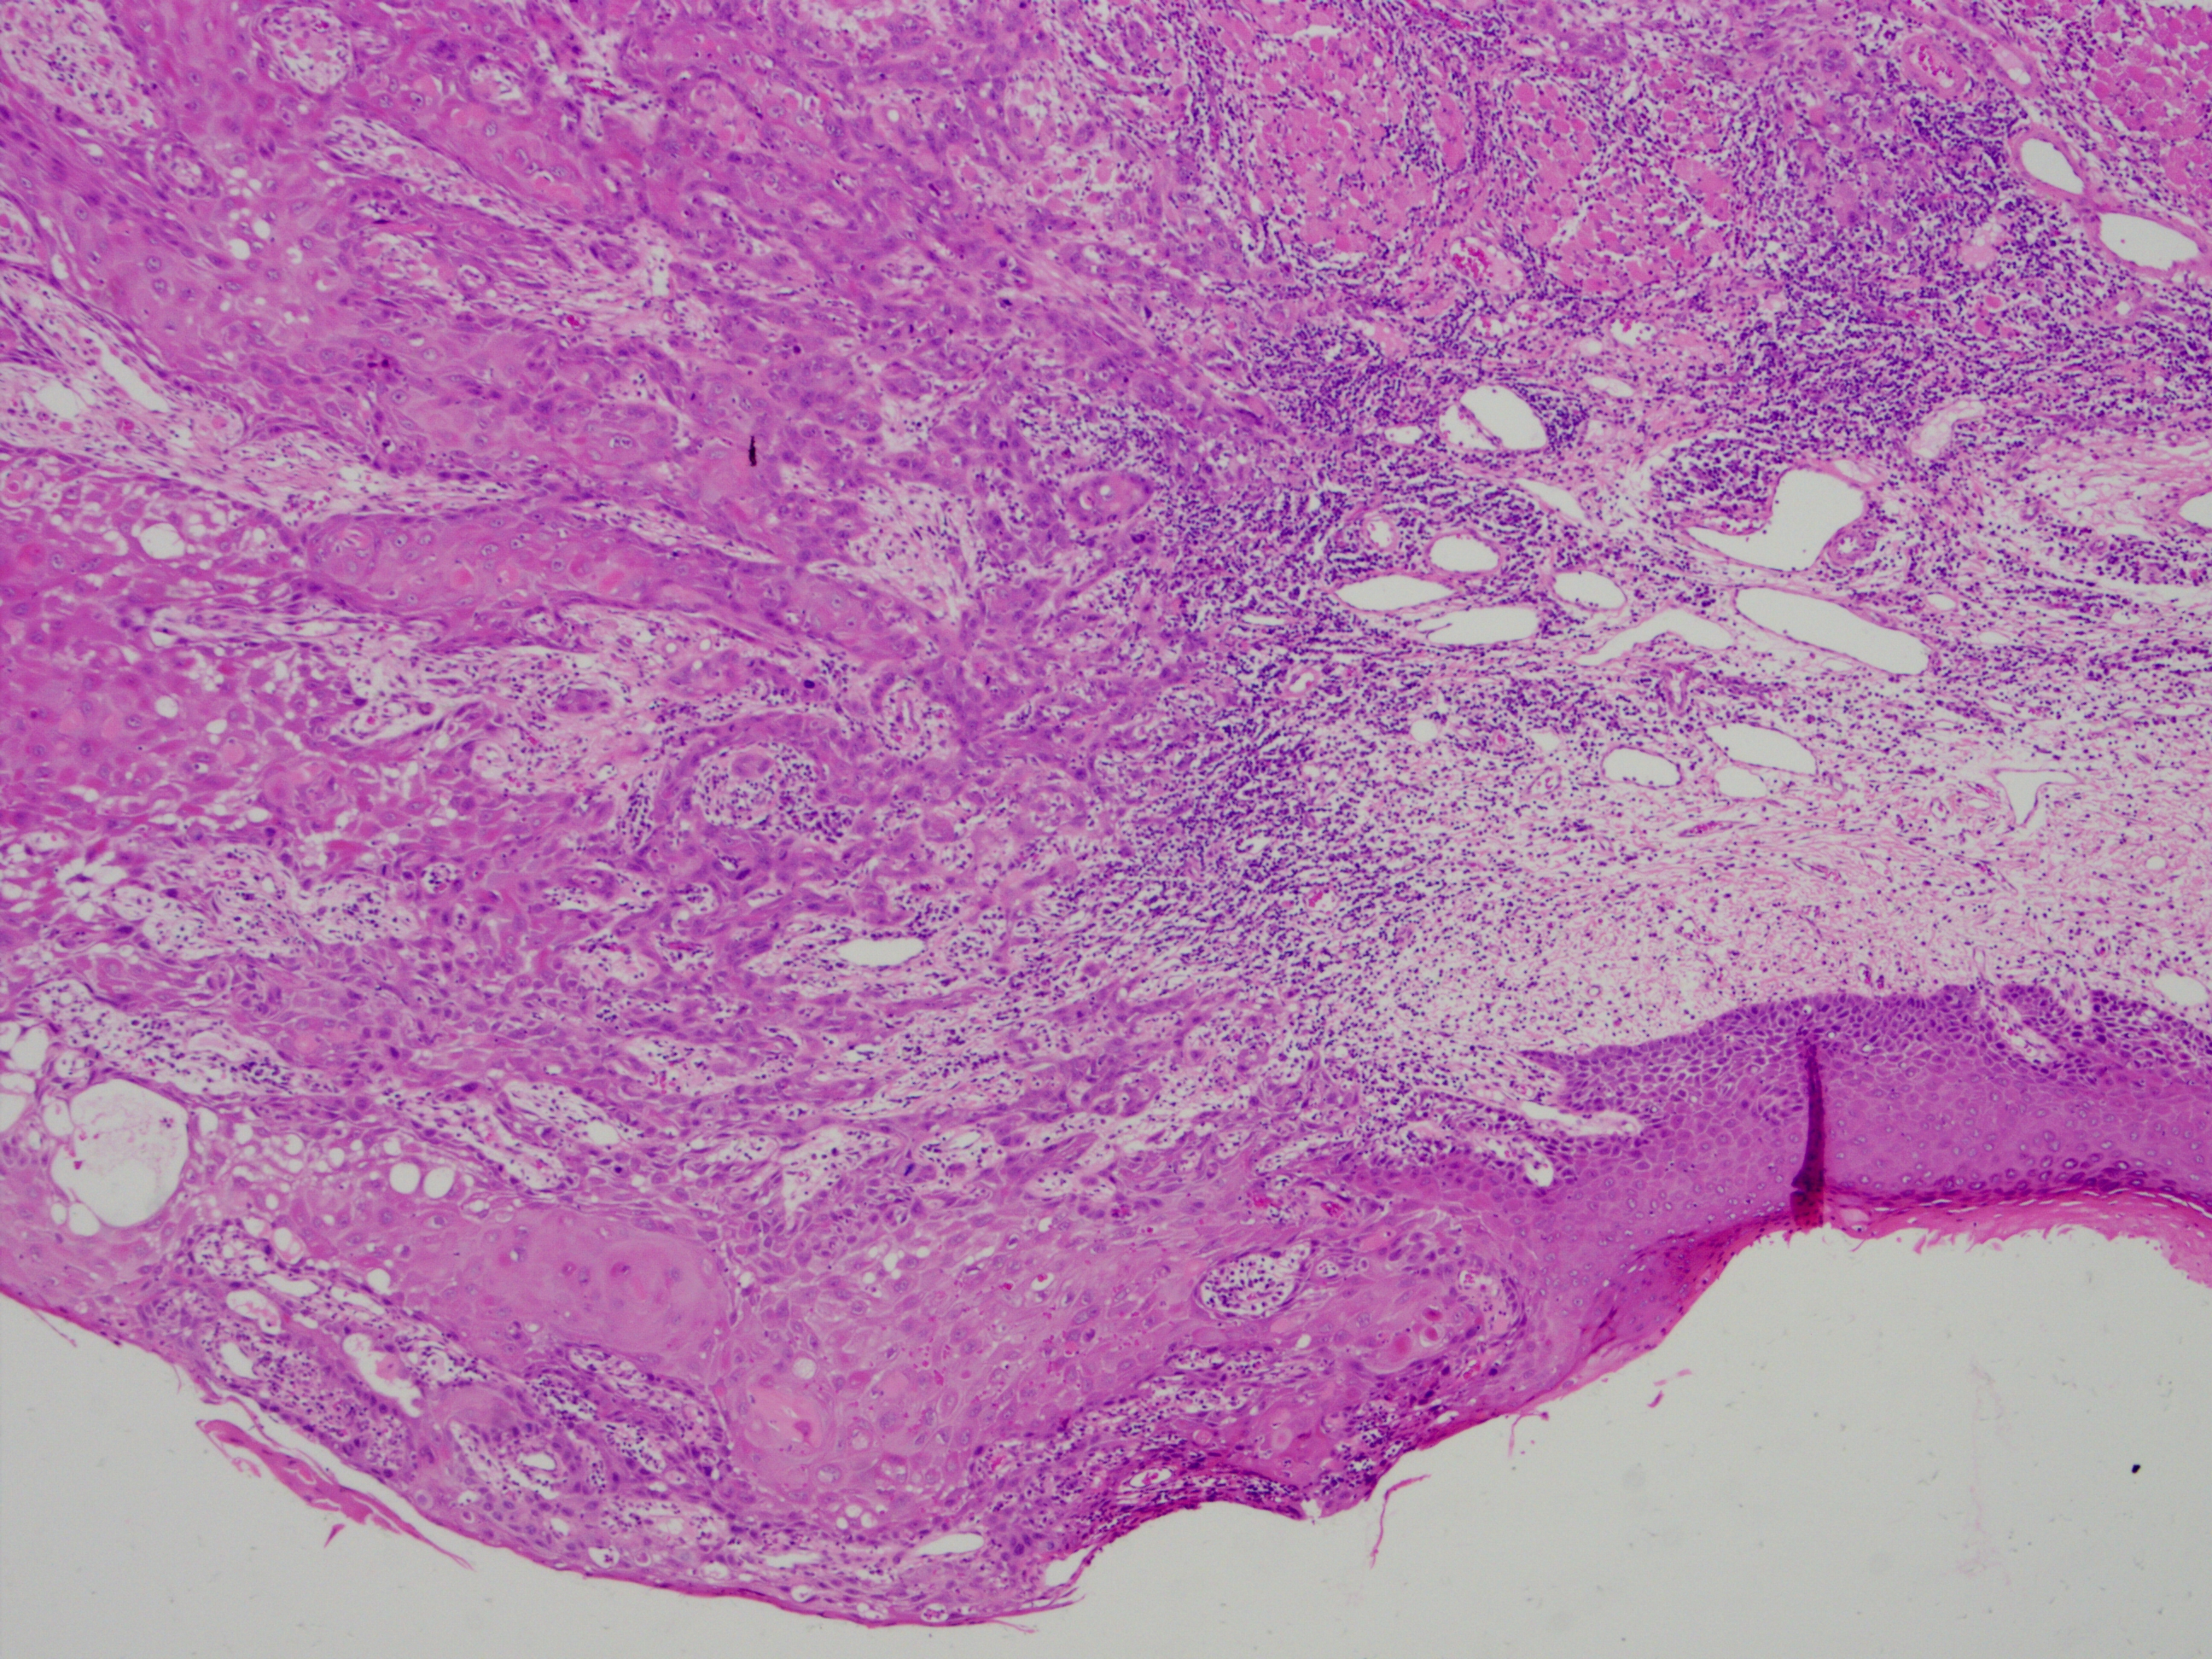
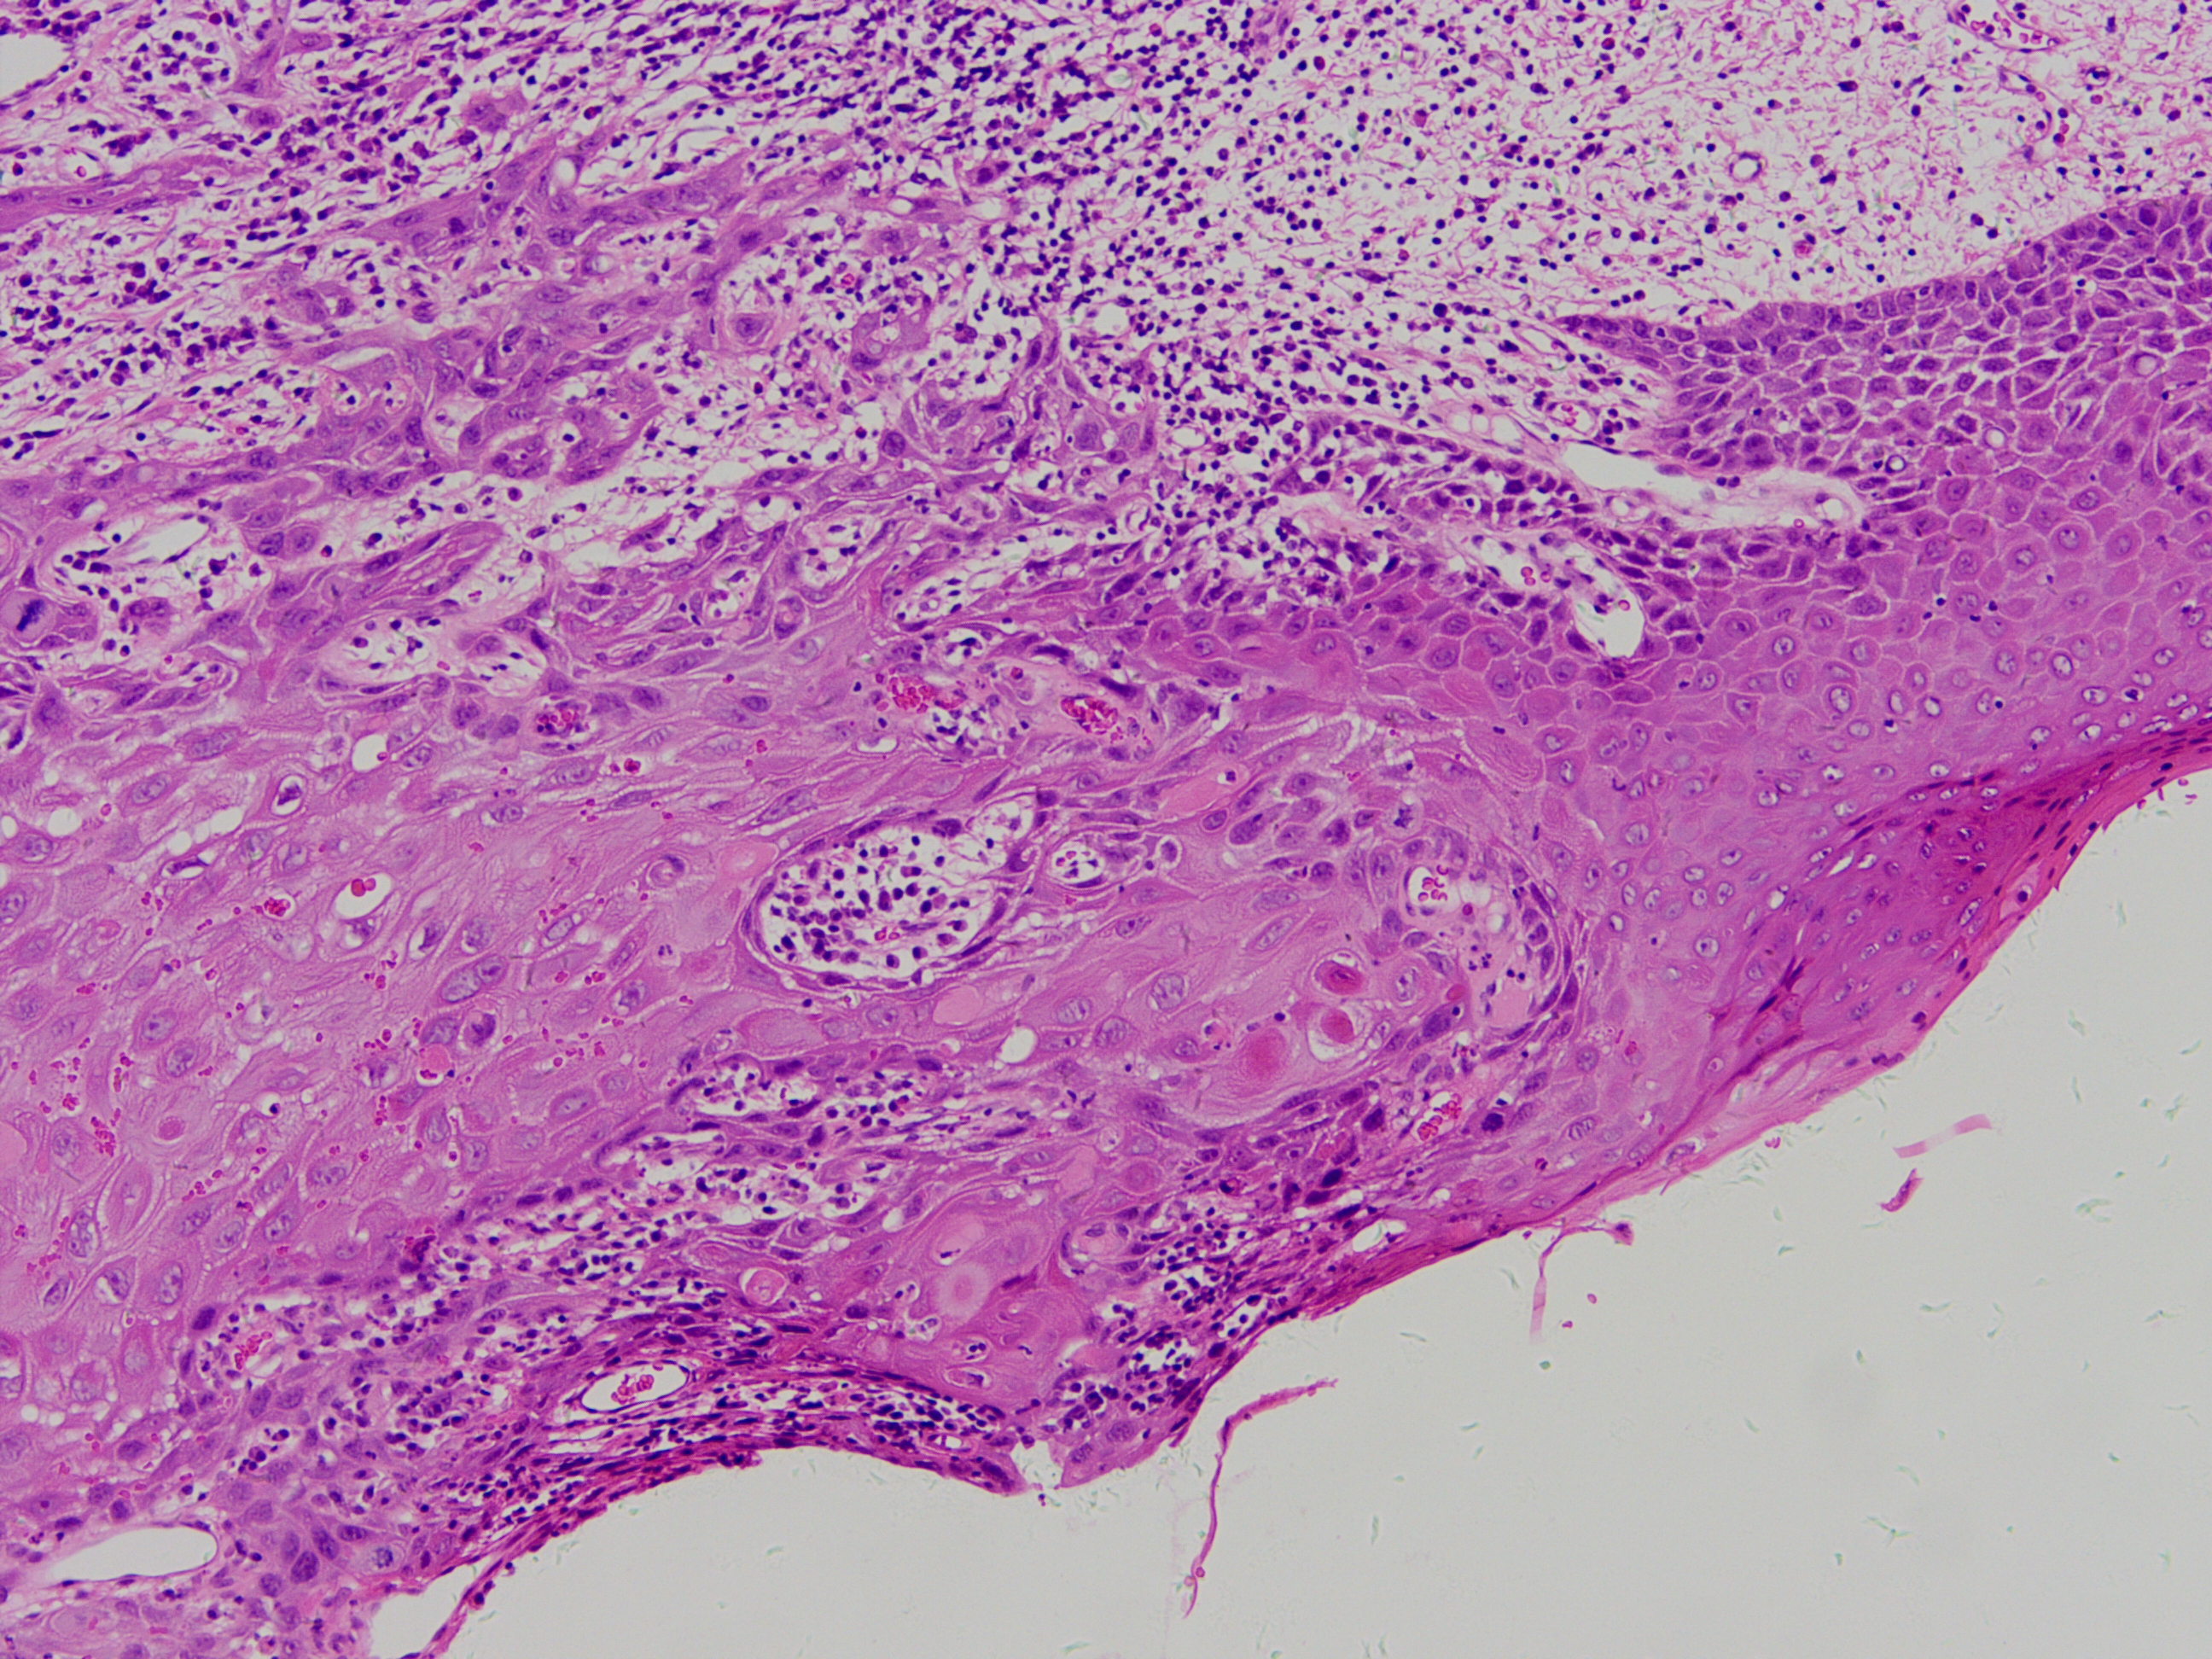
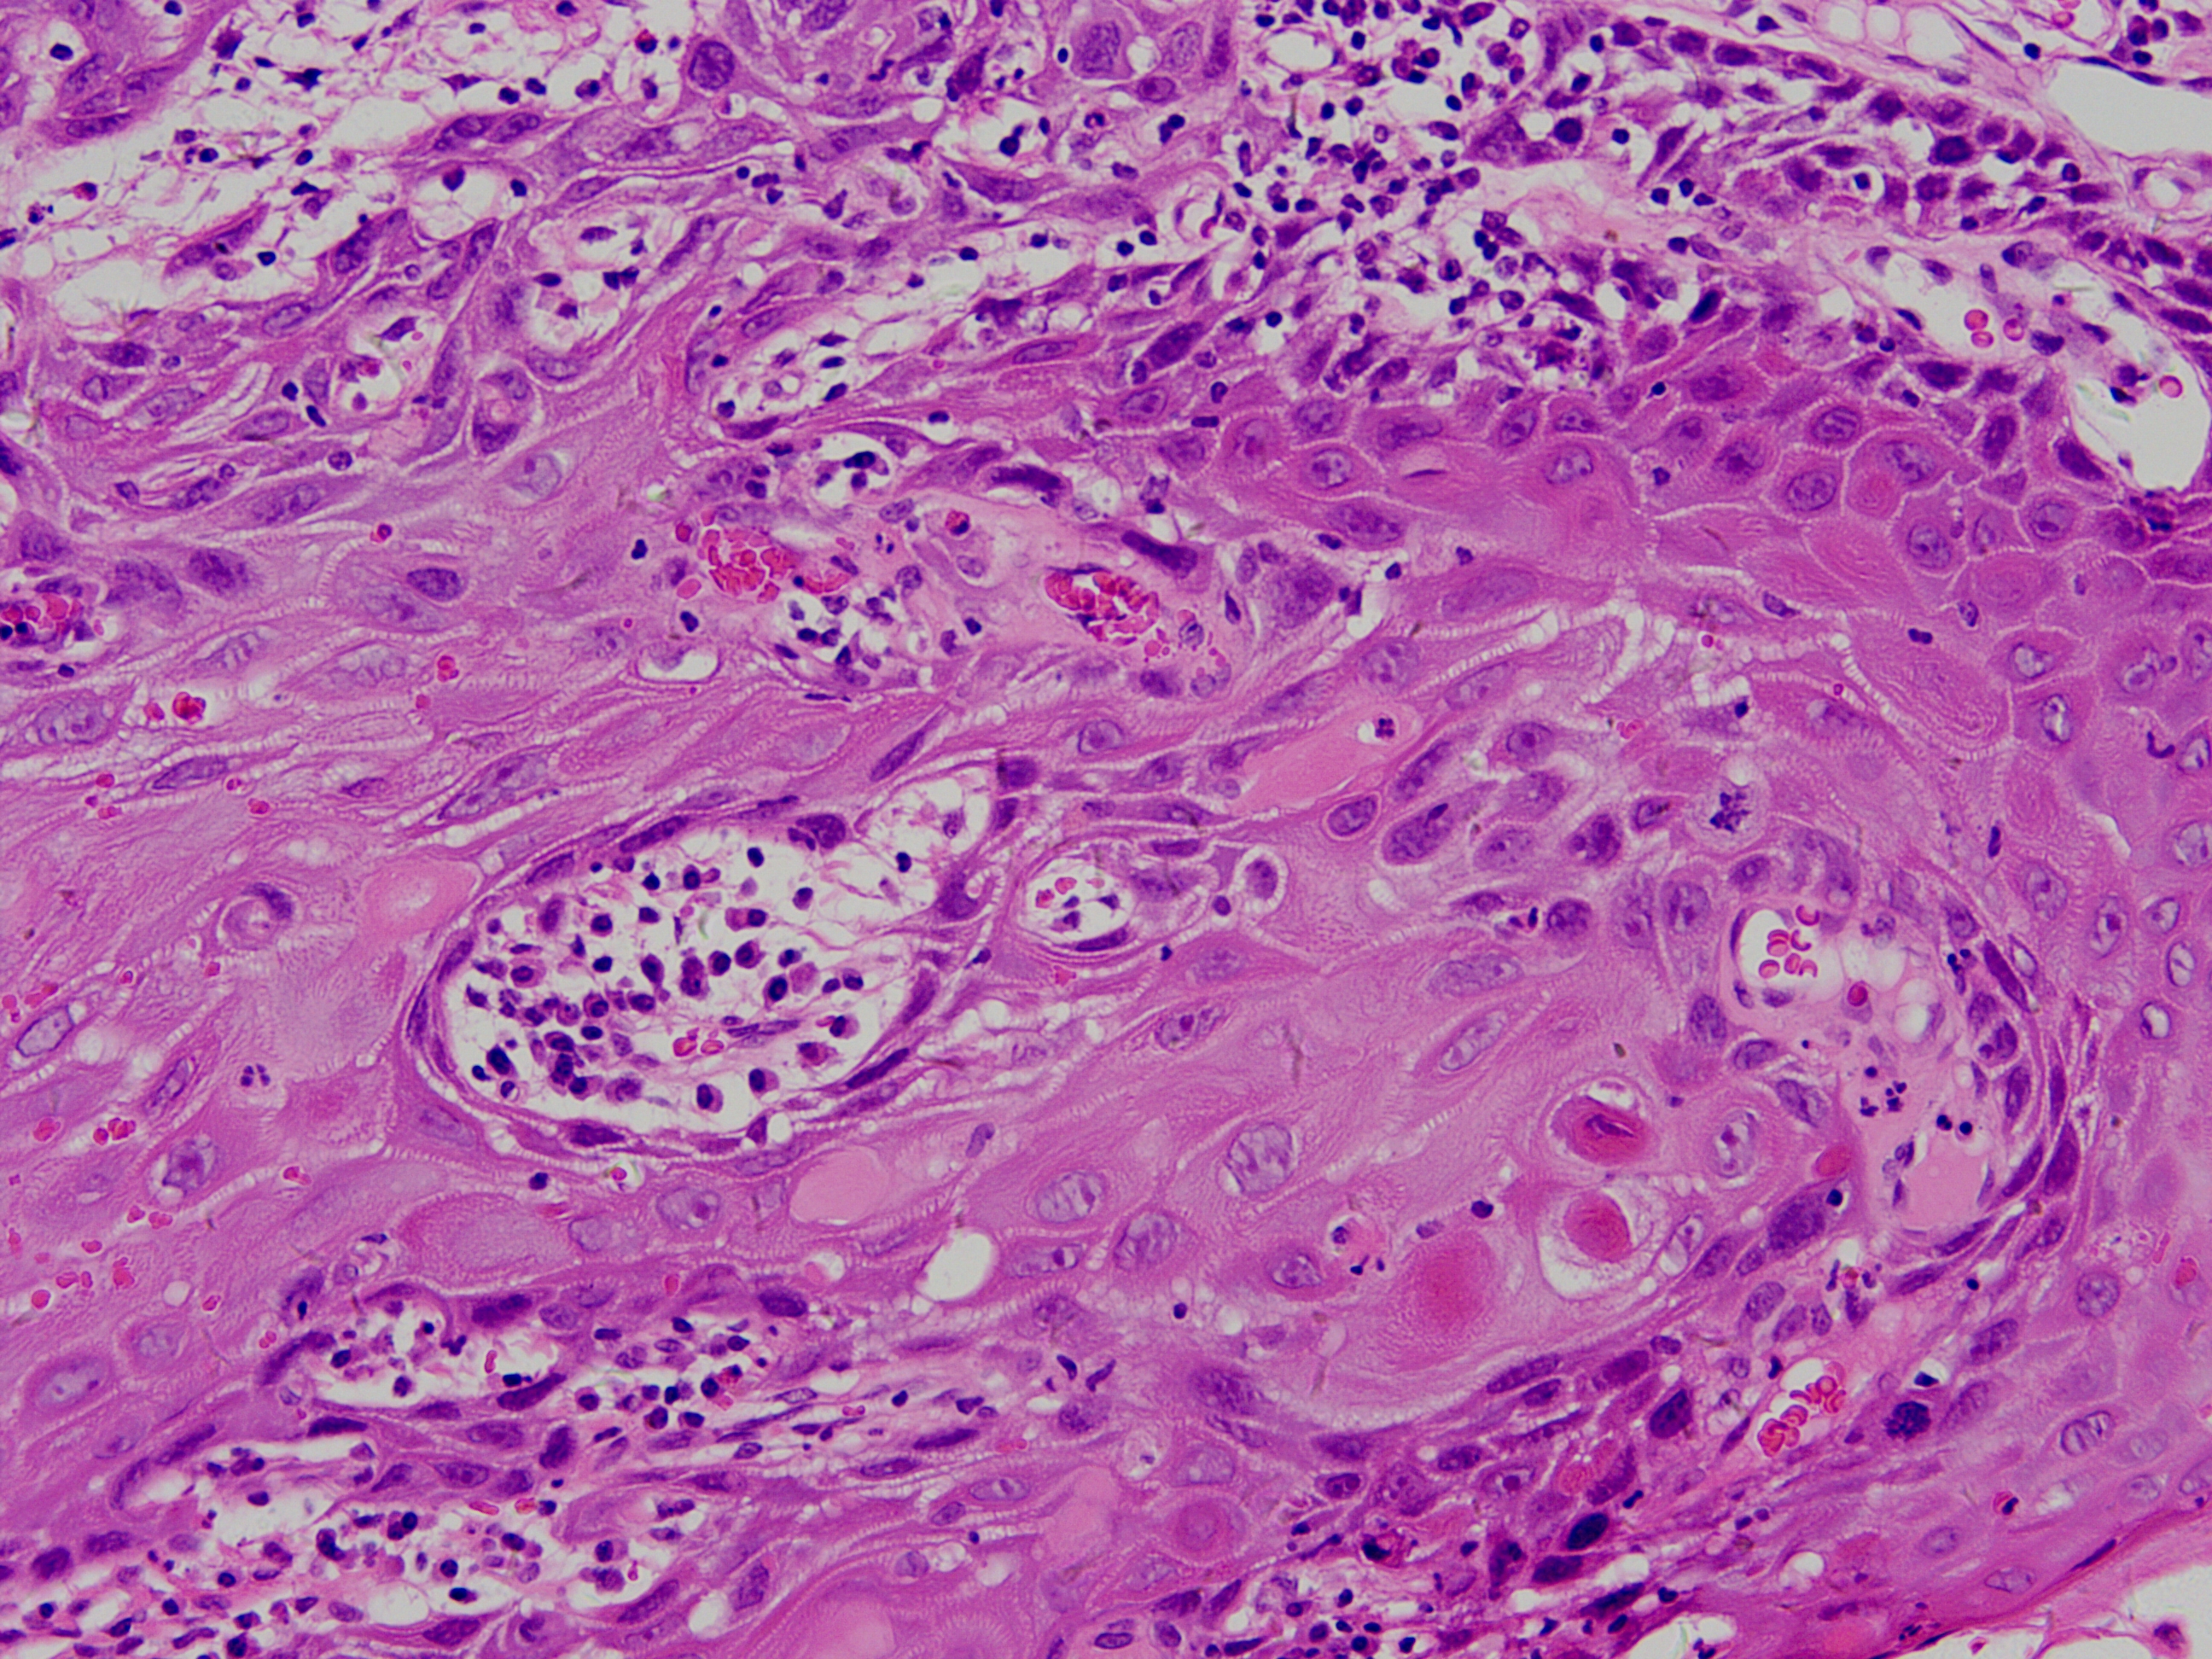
H&E section from the tongue showing the tumor using 4x, 10x and 20x objectives, in that order.
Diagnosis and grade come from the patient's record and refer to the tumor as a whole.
The diagnosis is squamous cell carcinoma (SCC), well differentiated.